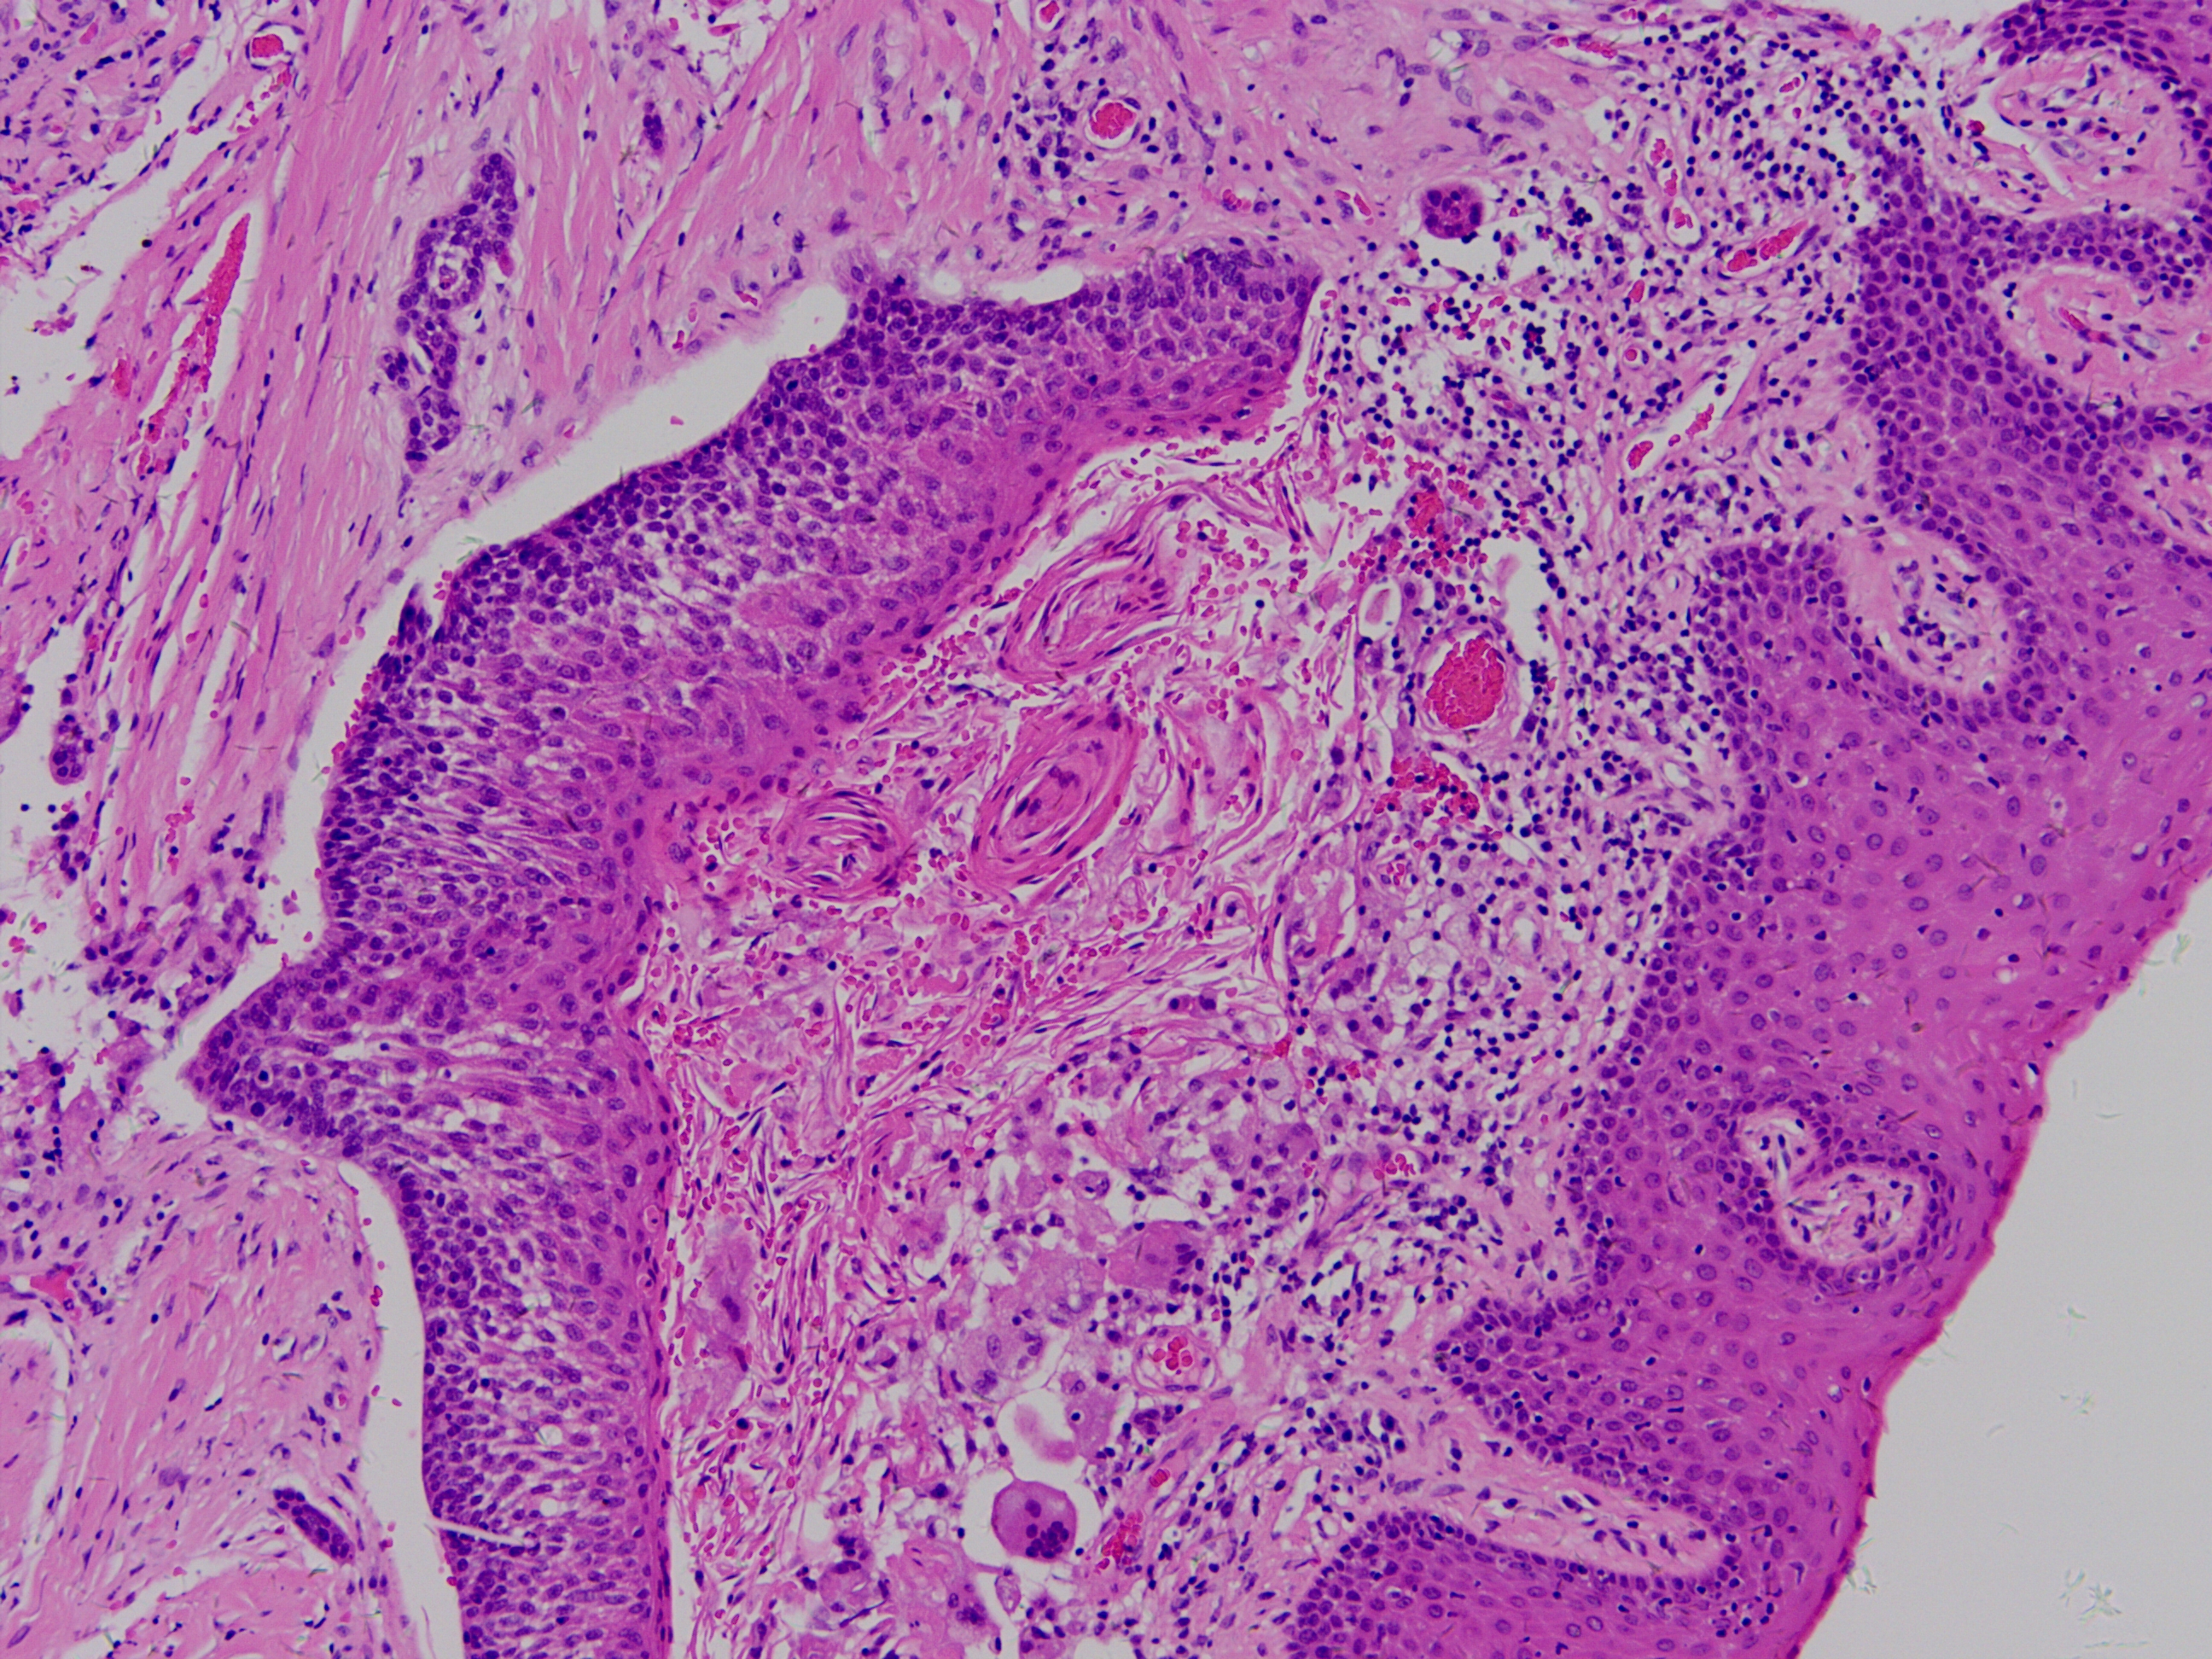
View 1: original magnification x100.
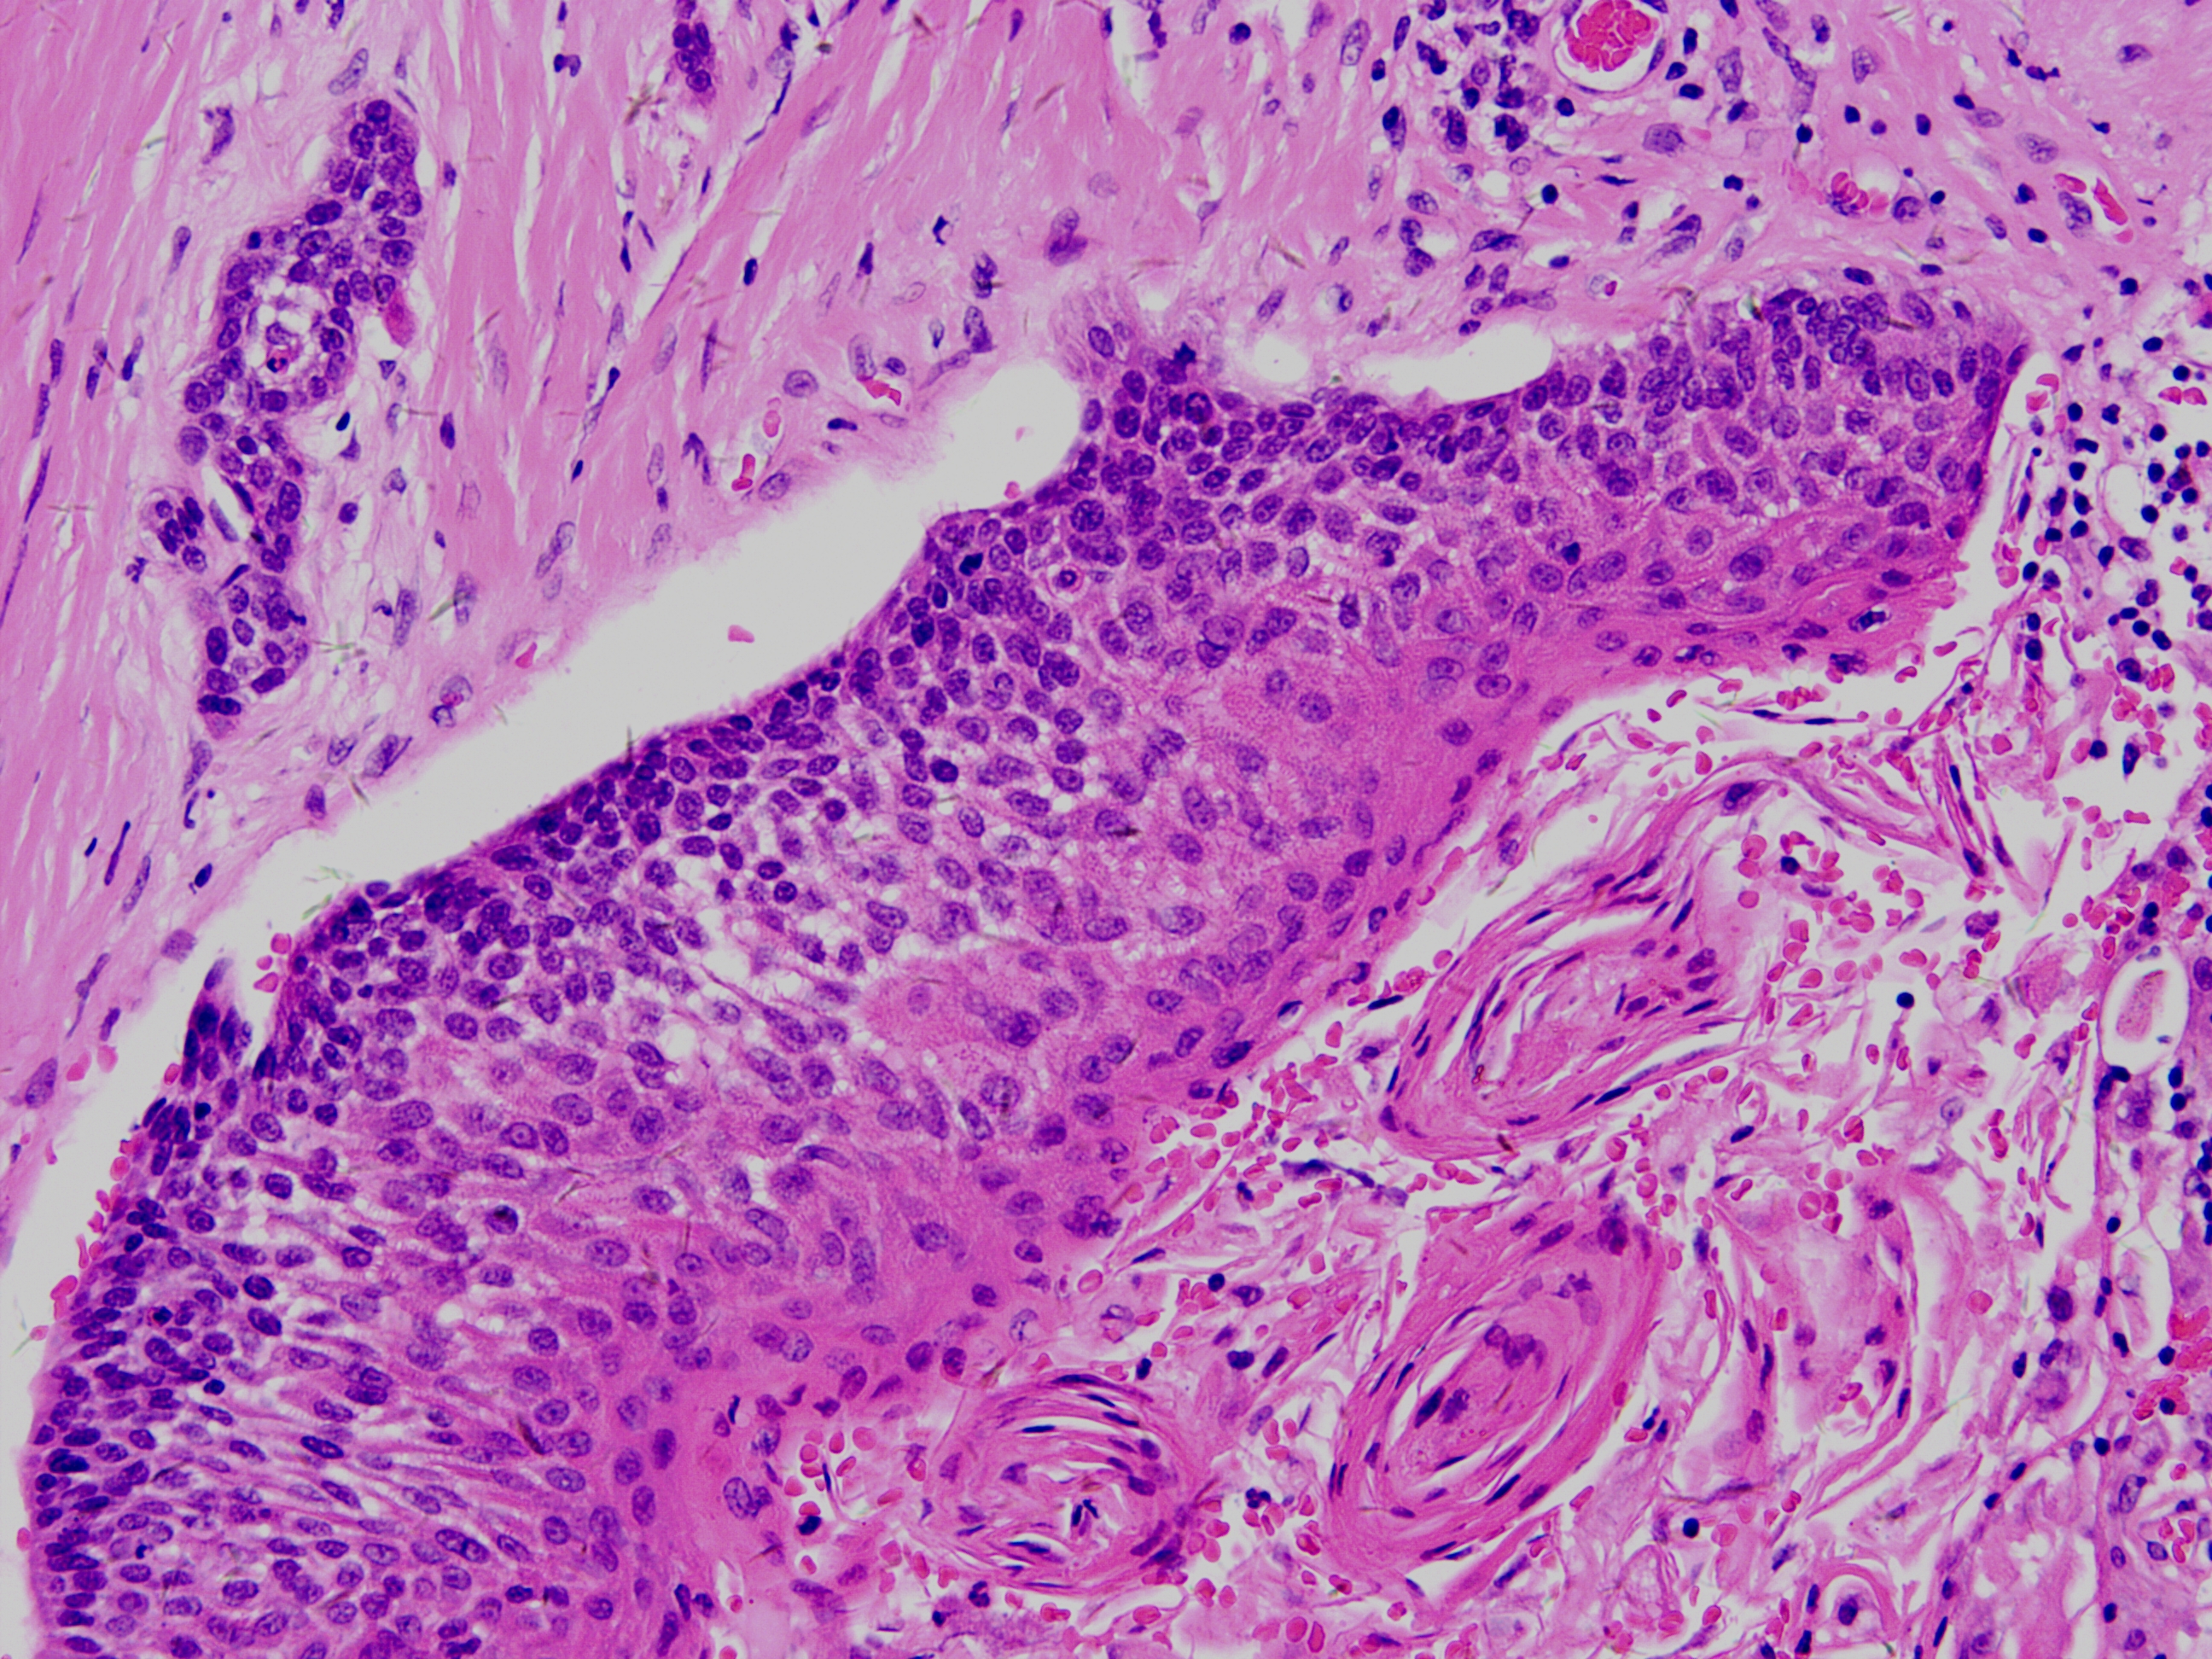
View 2: original magnification x200.
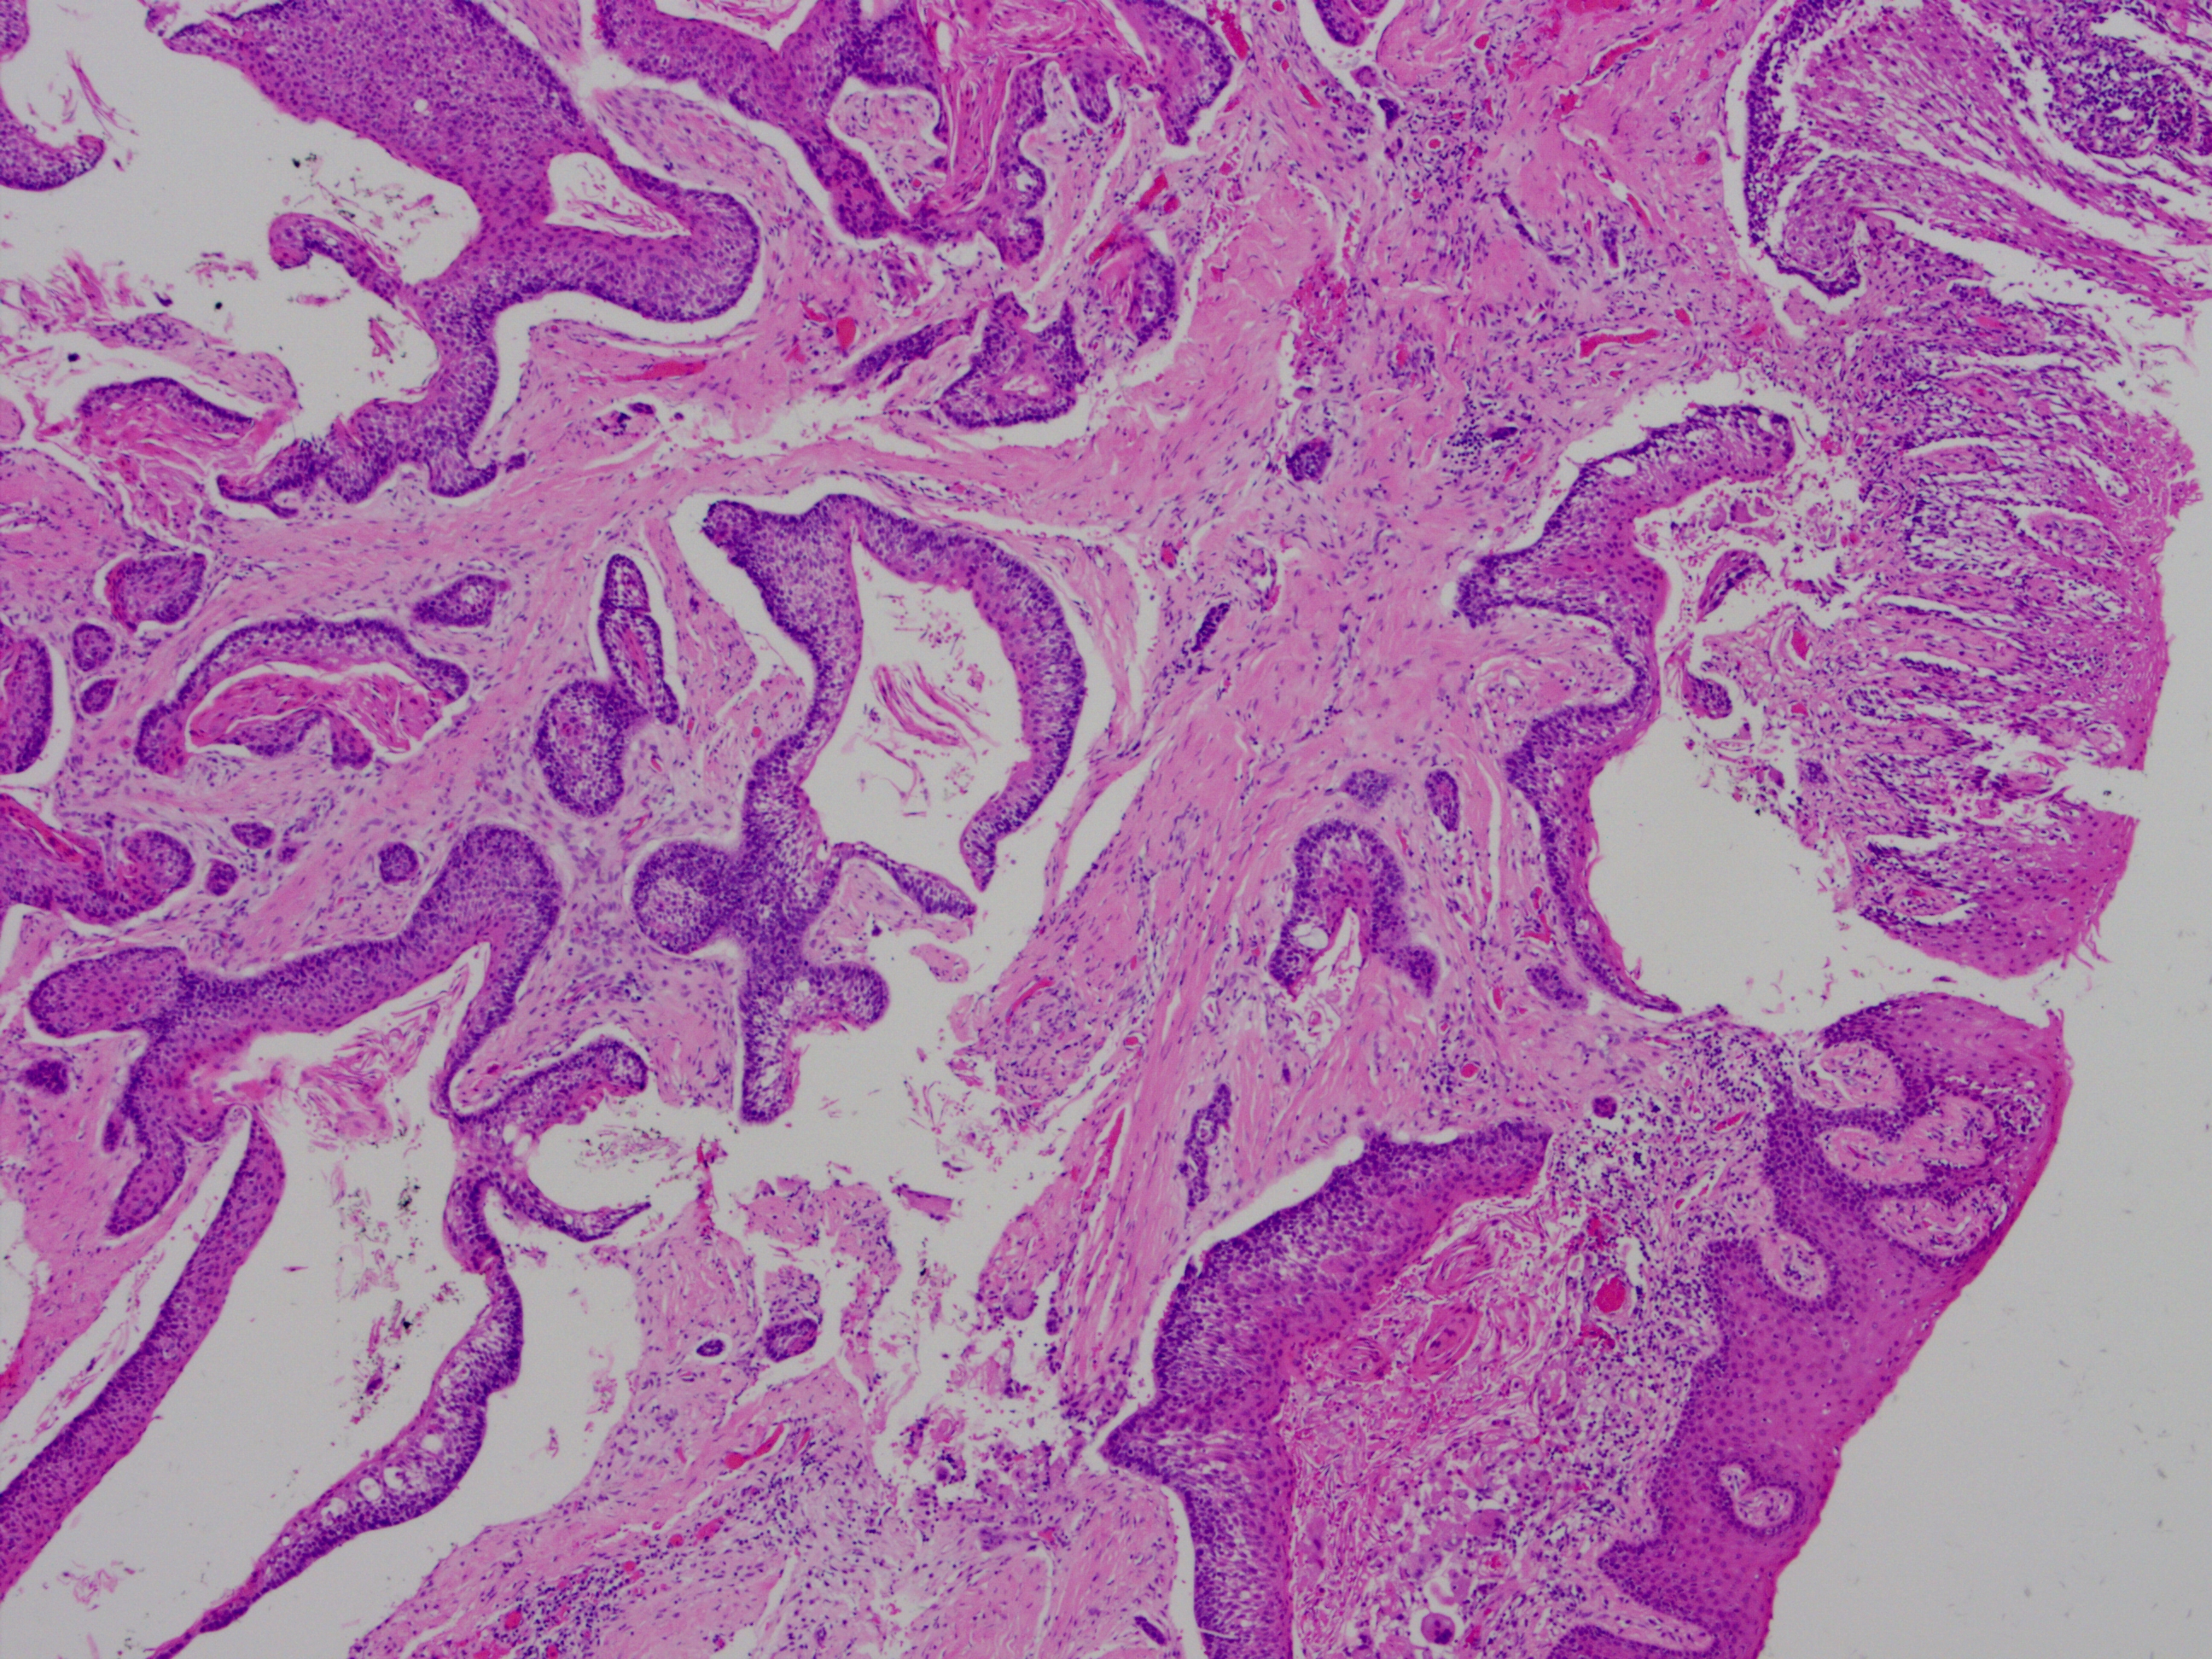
View 3: original magnification x40.
Histology of a lesion of the tongue (H&E). The pathologist photographed the tumor.
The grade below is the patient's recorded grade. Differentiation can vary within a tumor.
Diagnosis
Oral squamous cell carcinoma, moderately differentiated.